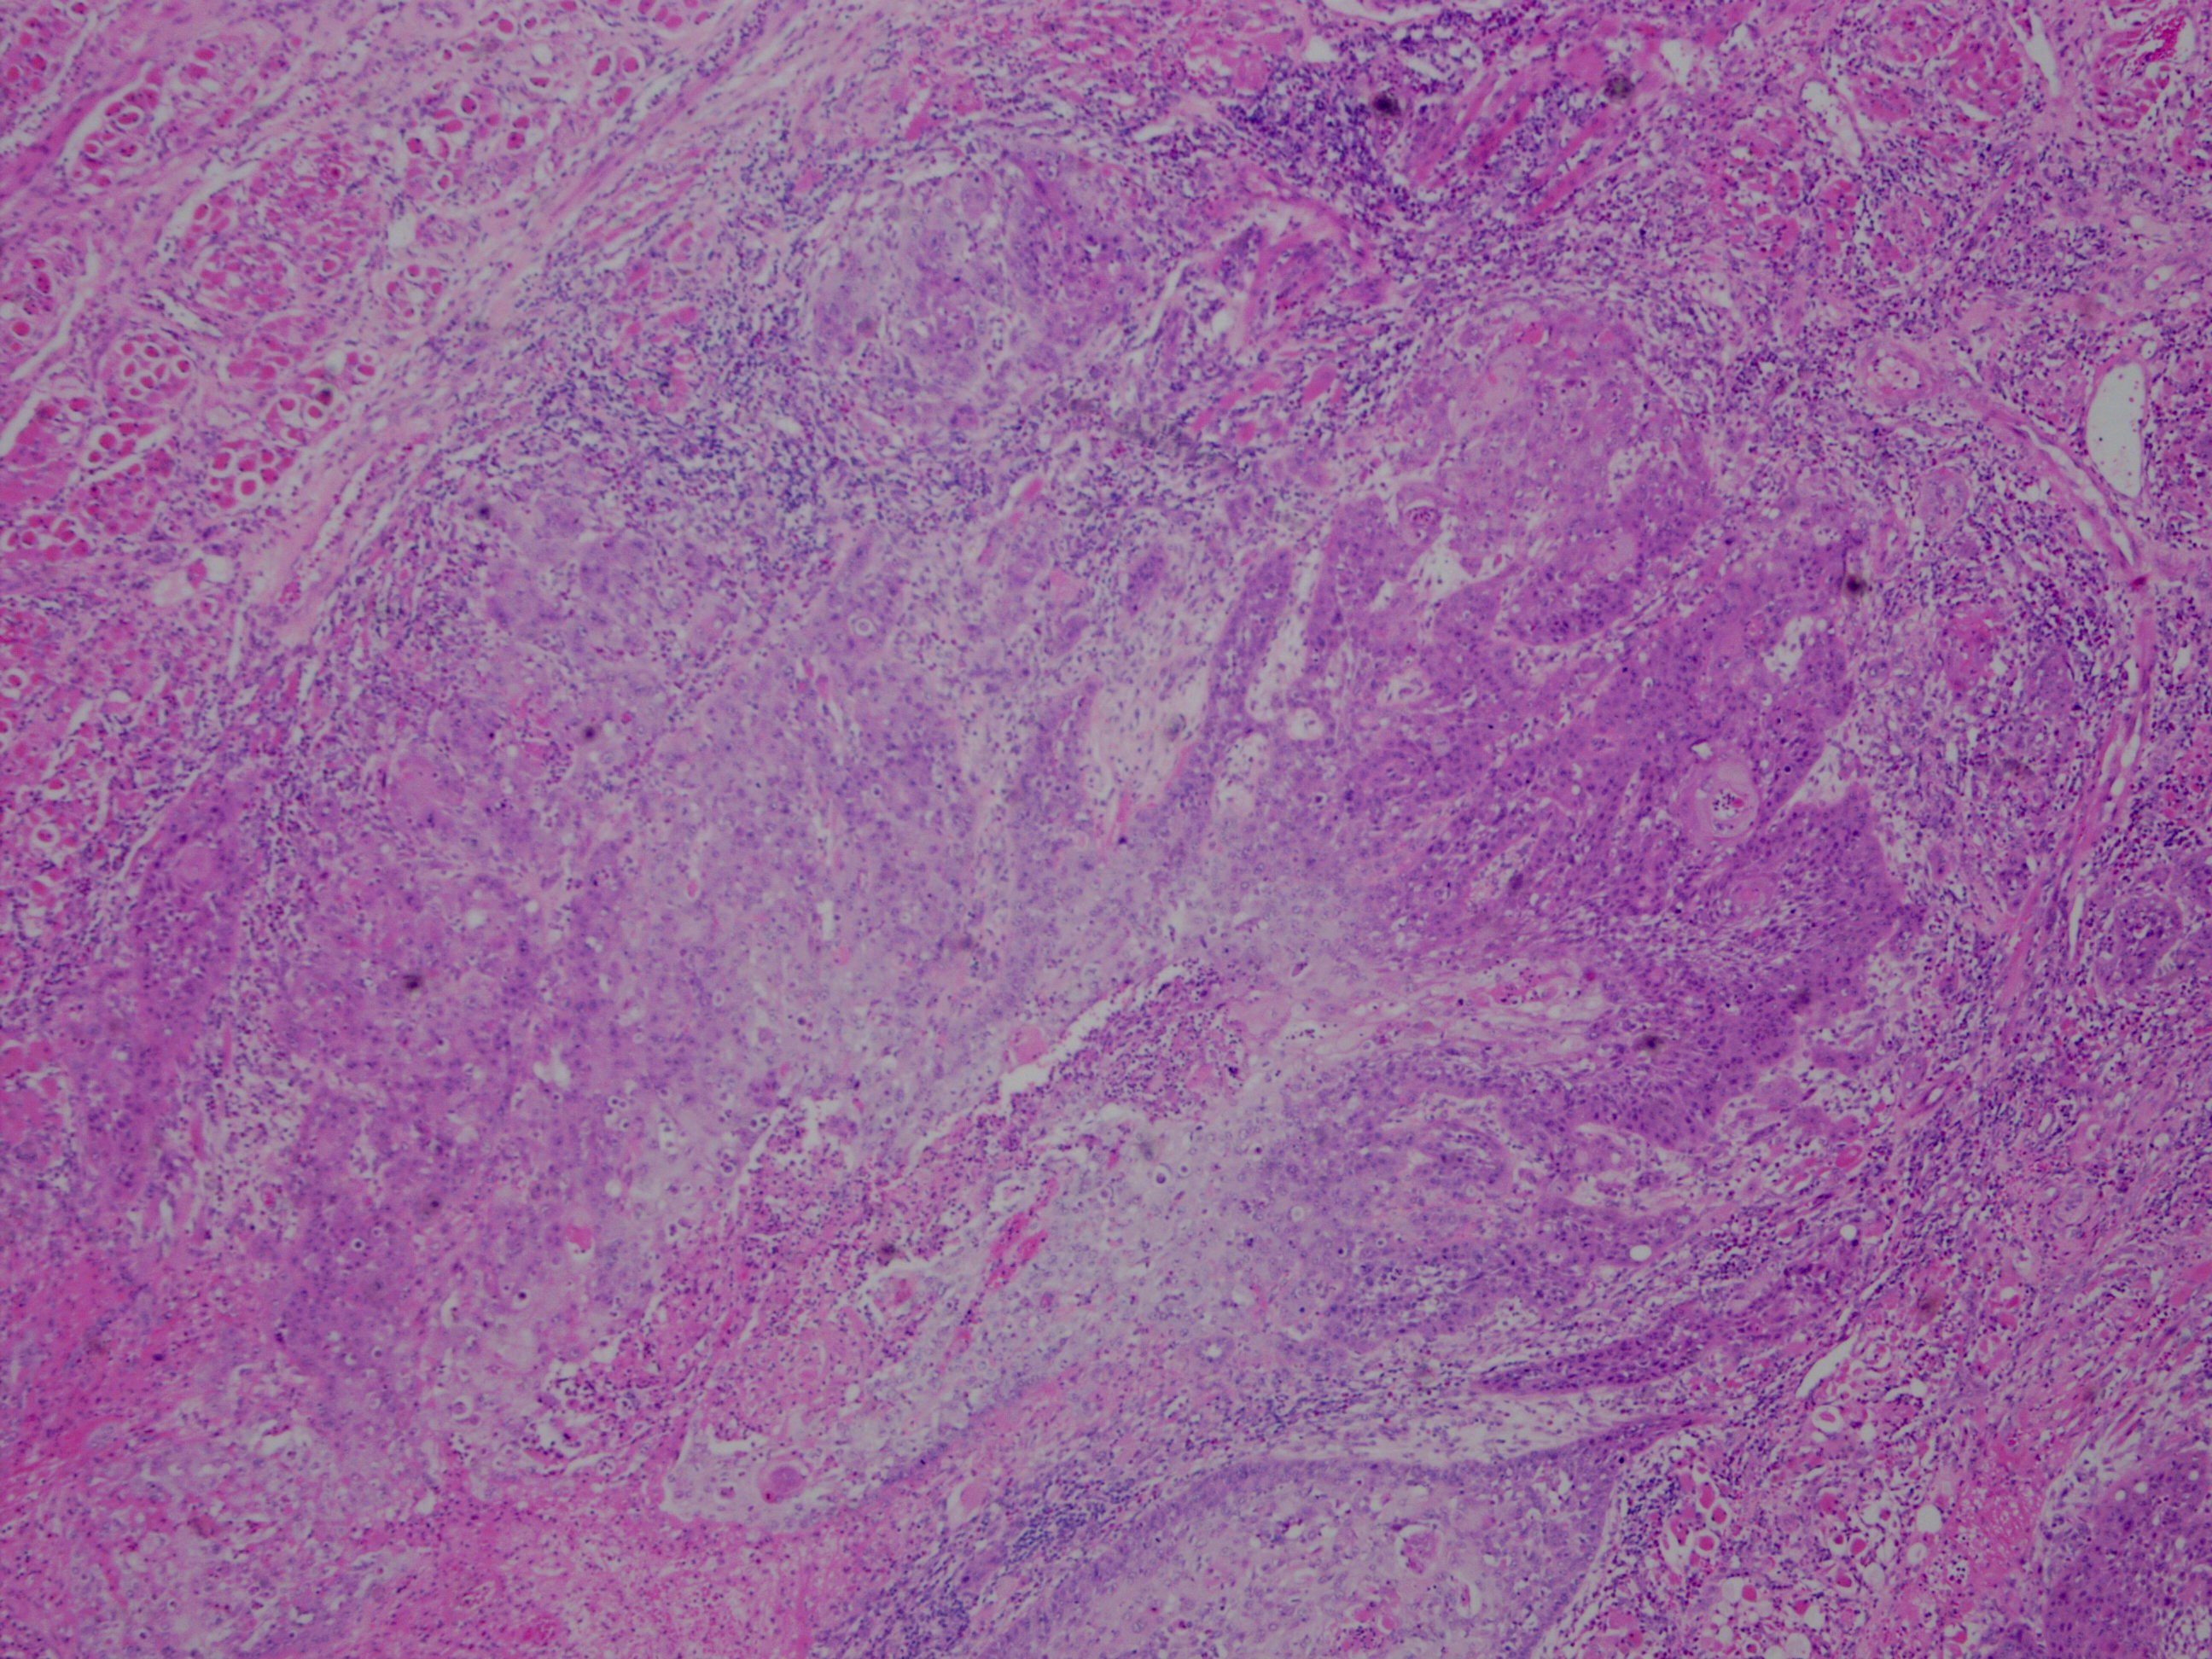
Above: ×40.
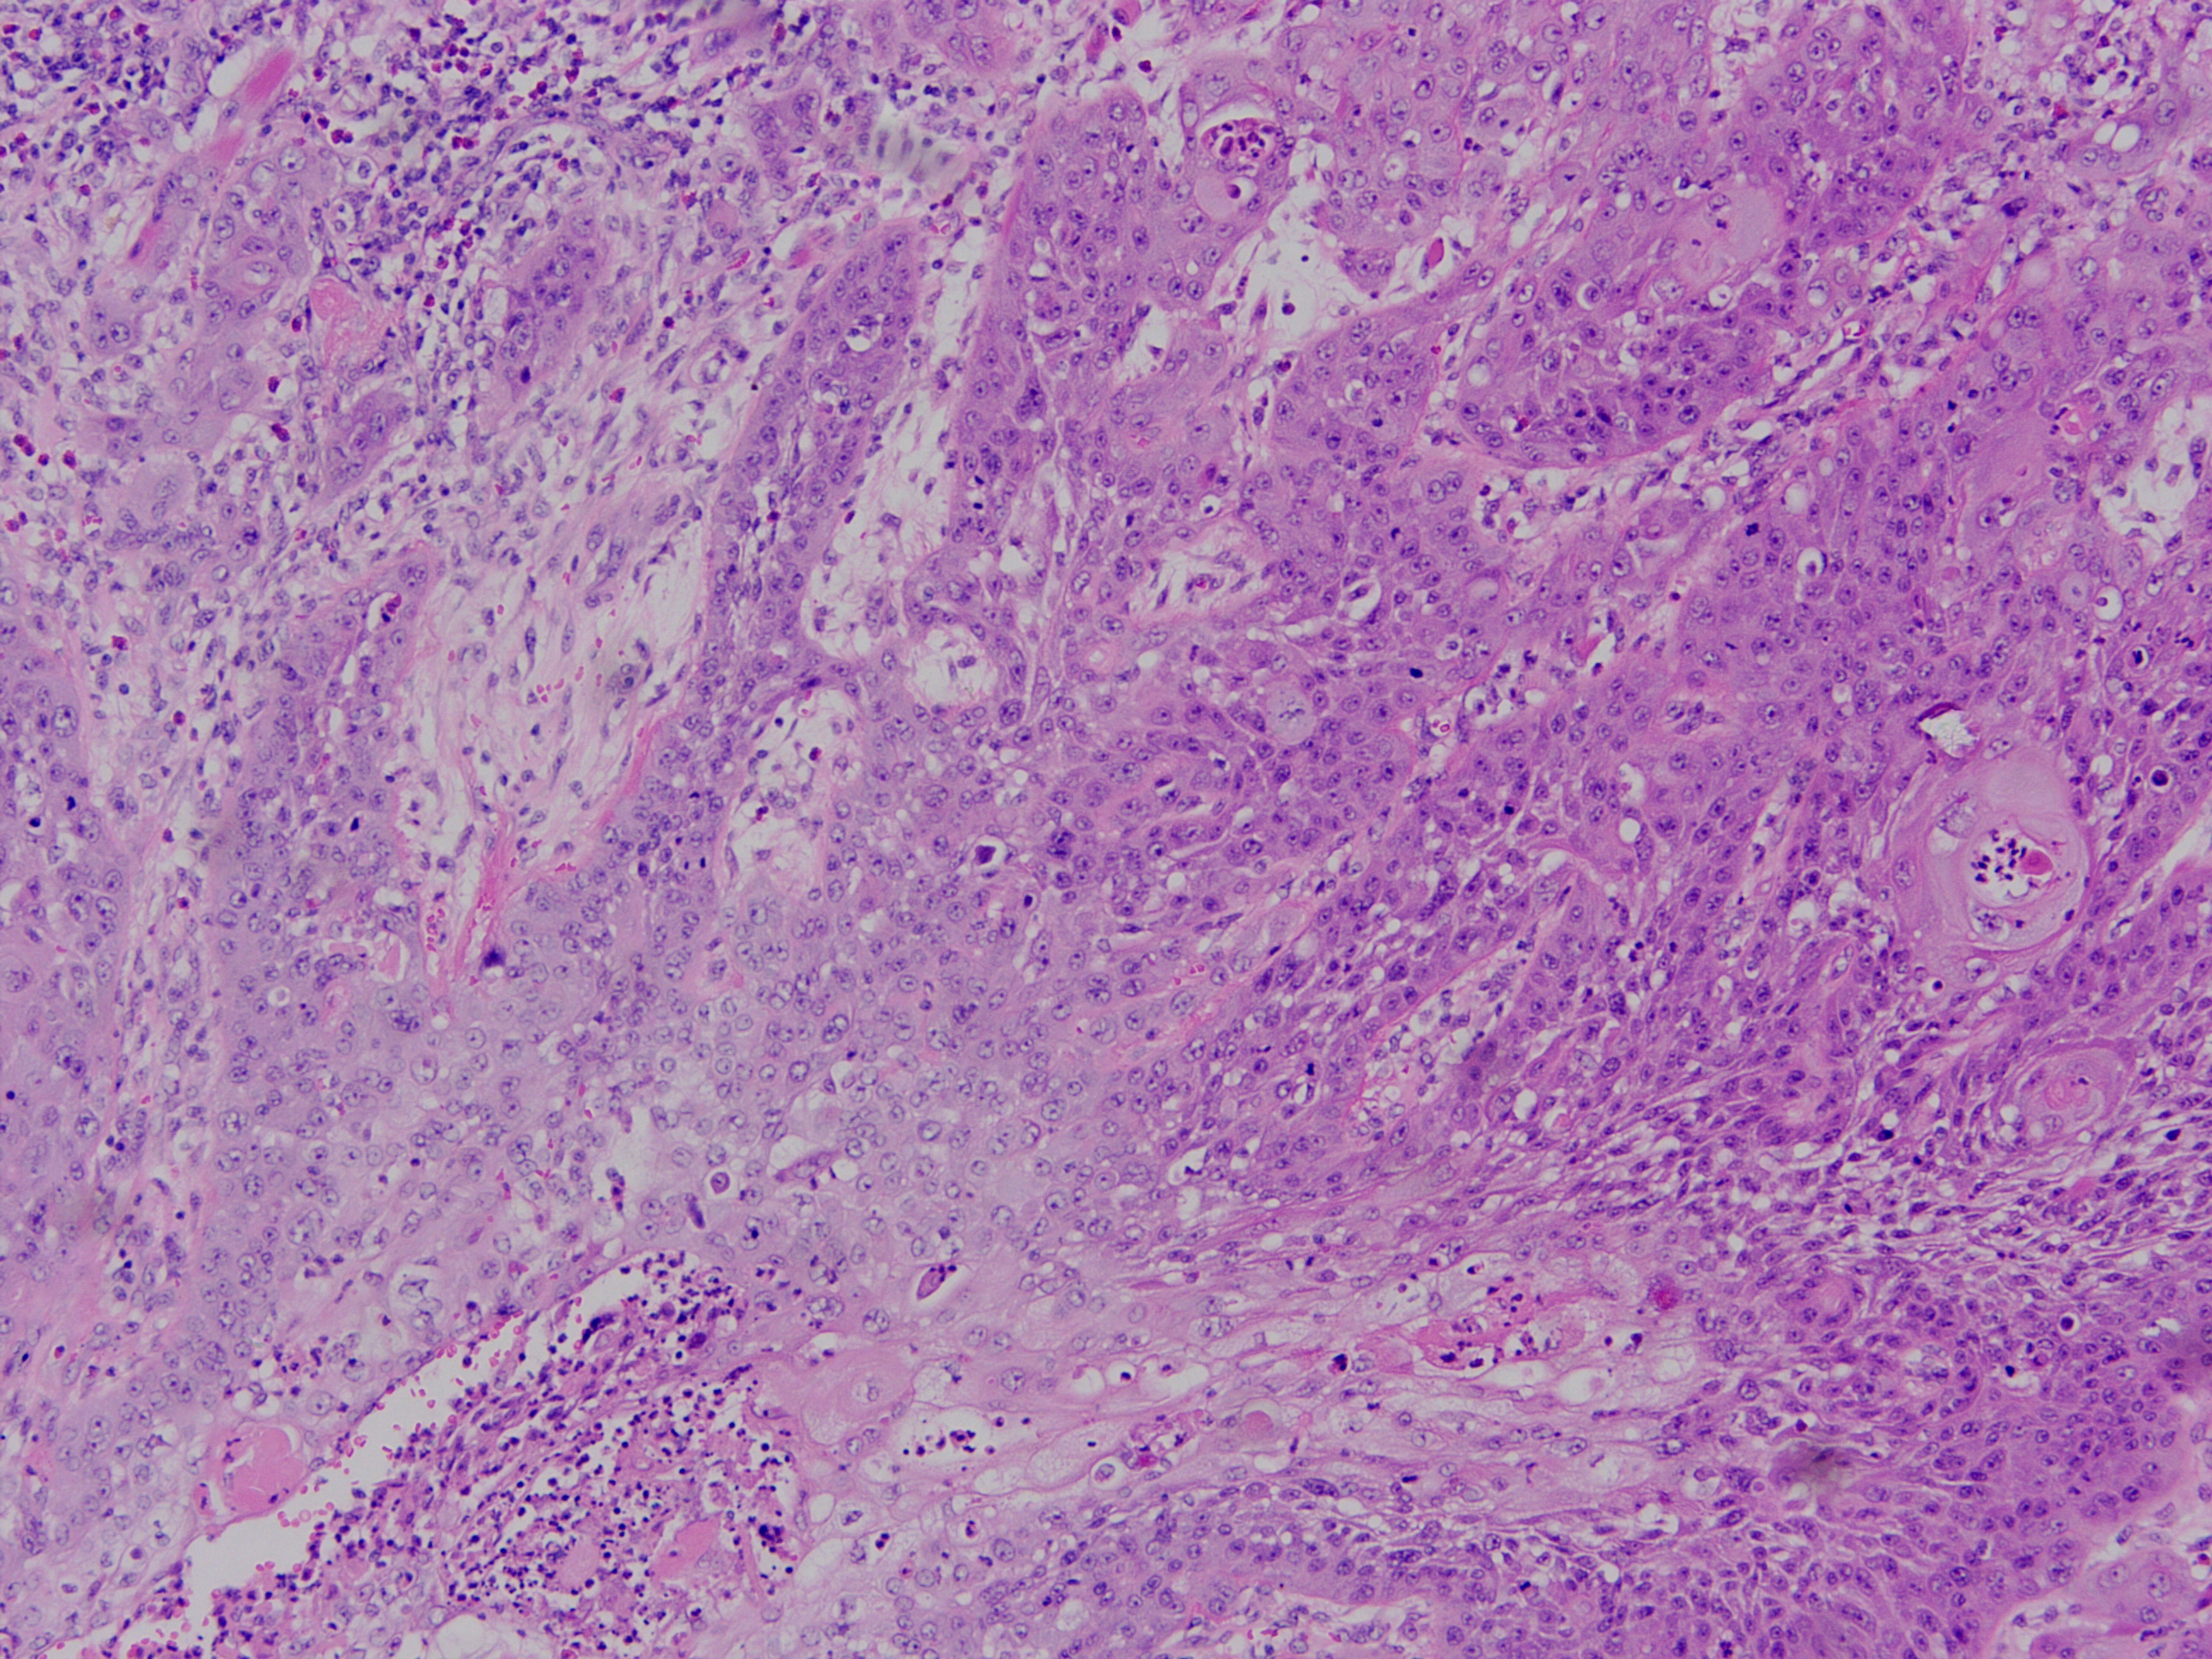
Above: ×100.
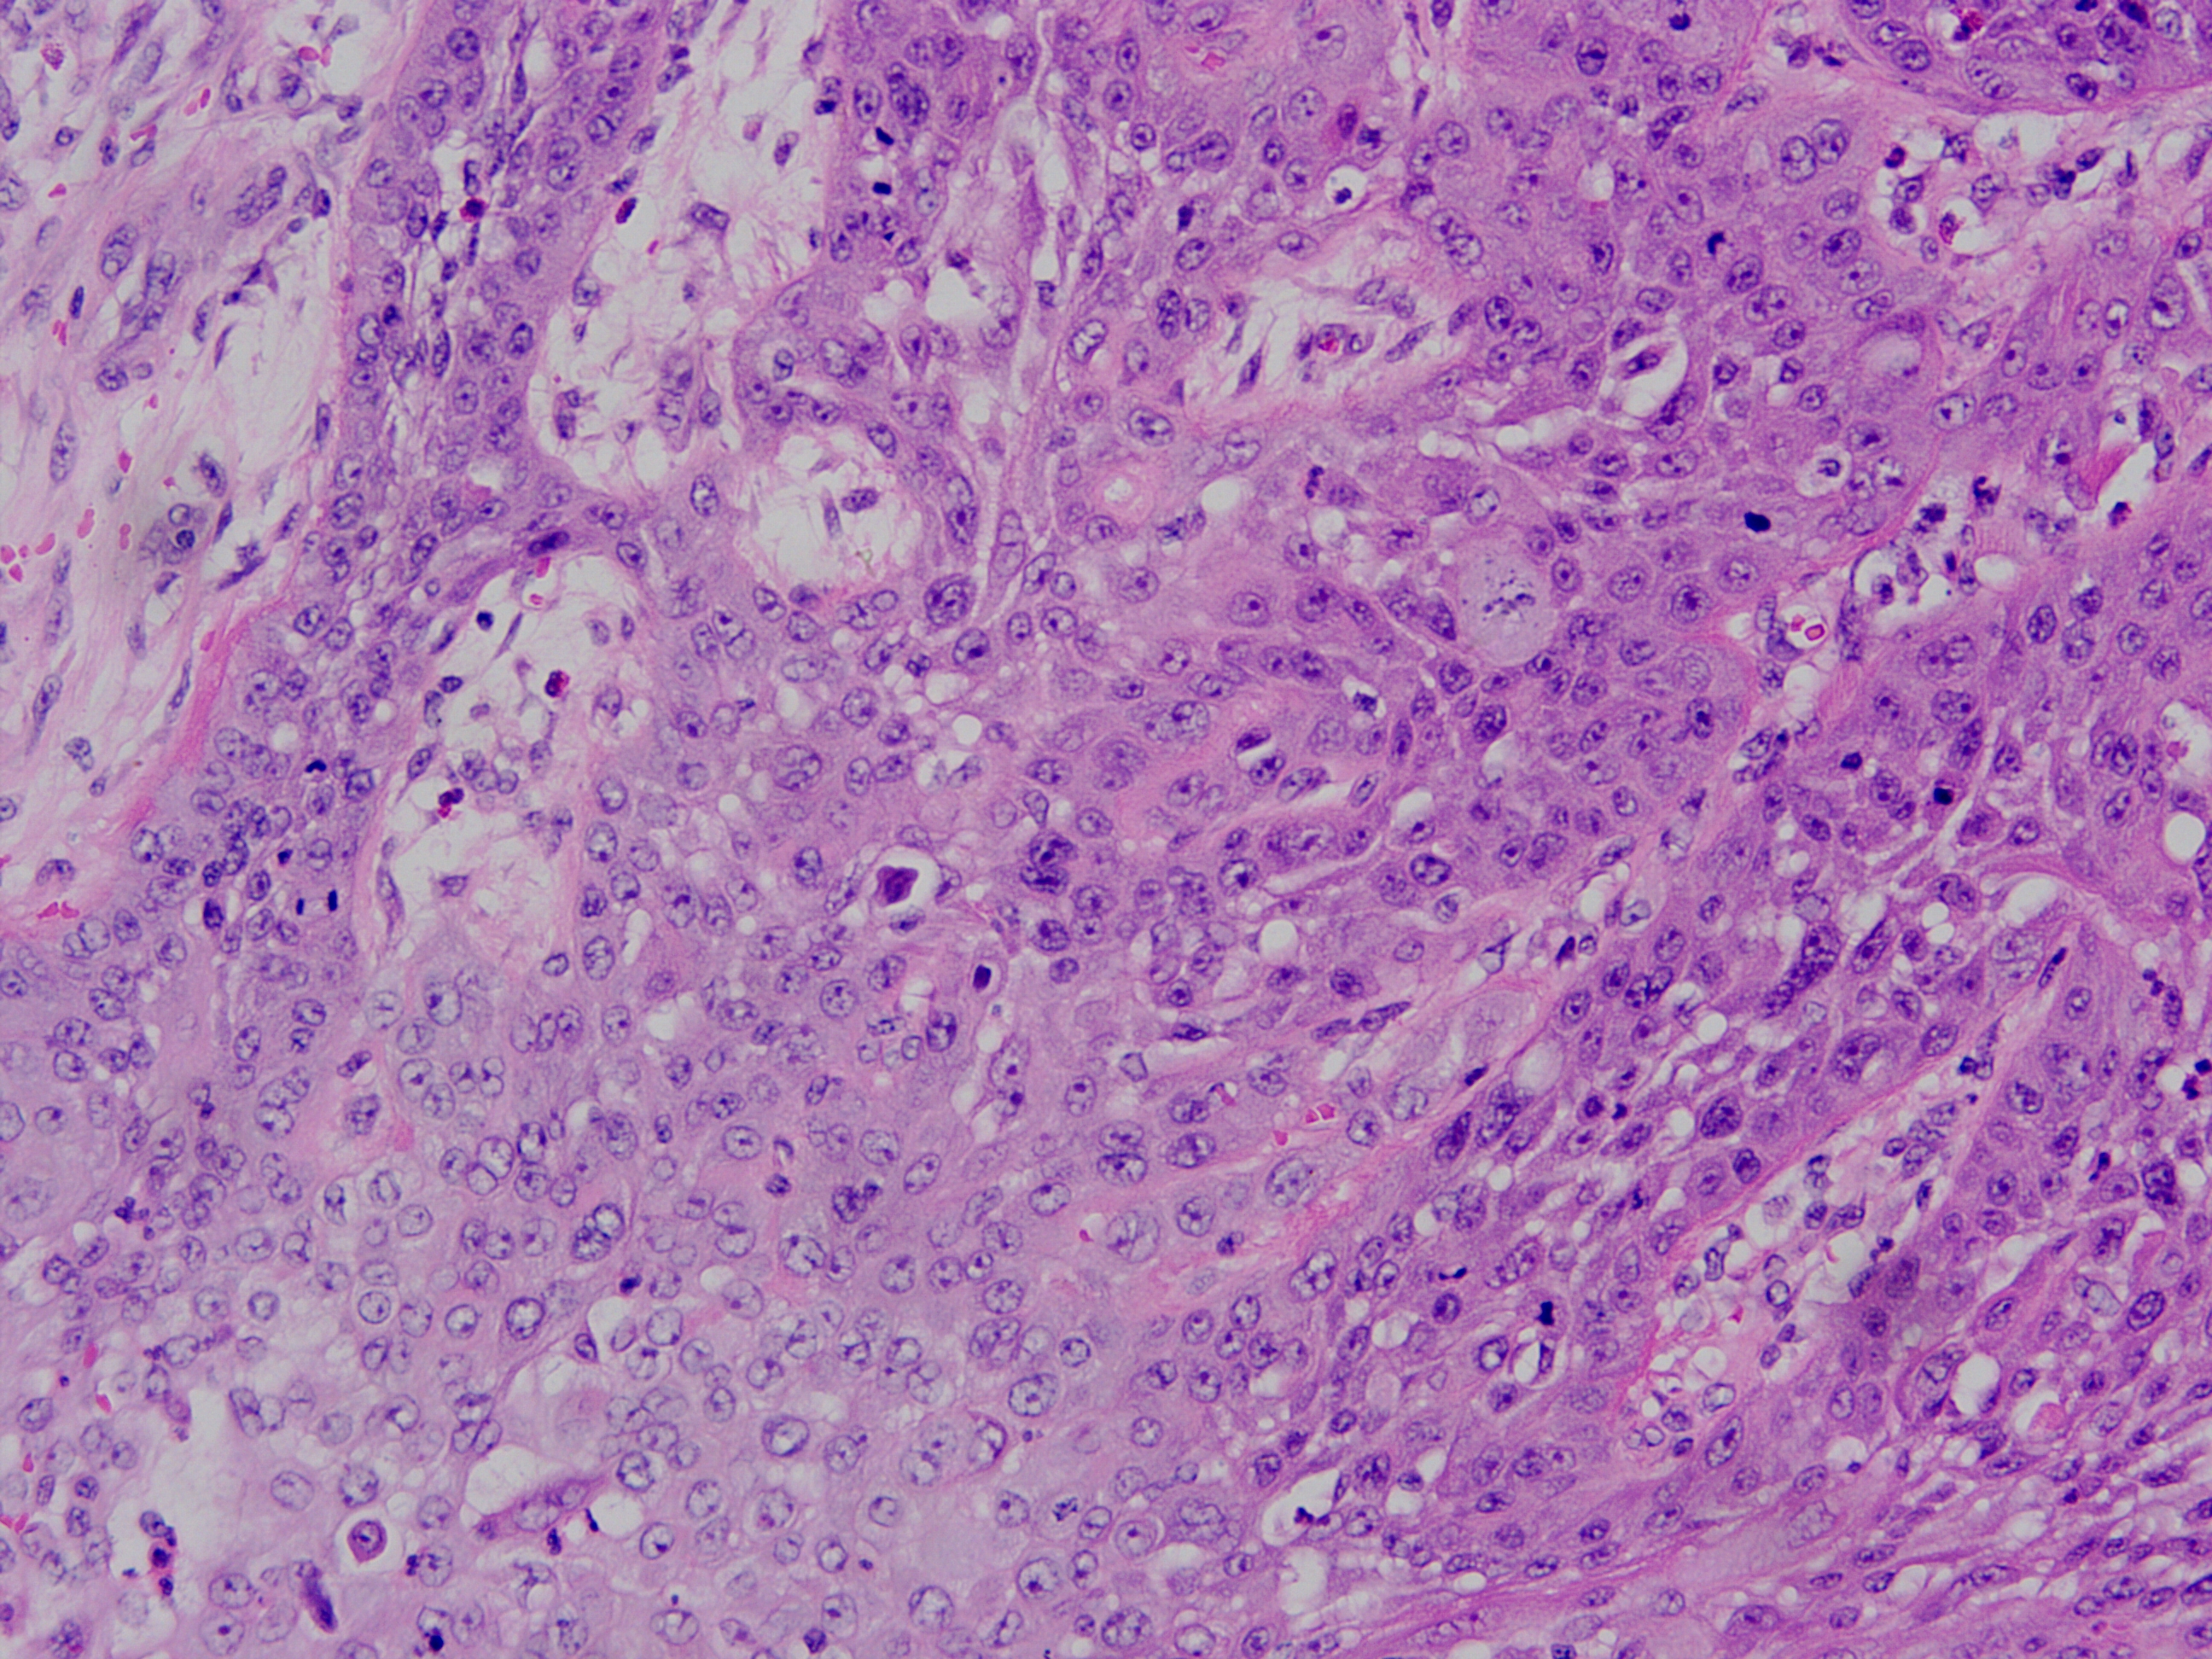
Above: ×200.
Hematoxylin and eosin section from the tongue, with the center of the lesion photographed through the microscope.
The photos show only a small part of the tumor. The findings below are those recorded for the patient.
The patient's tumor was reported as squamous cell carcinoma (SCC), moderately differentiated. No evidence of vascular invasion, perineural invasion or metastasis to head and neck lymph nodes is recorded. The surgical margin was clear of tumor.